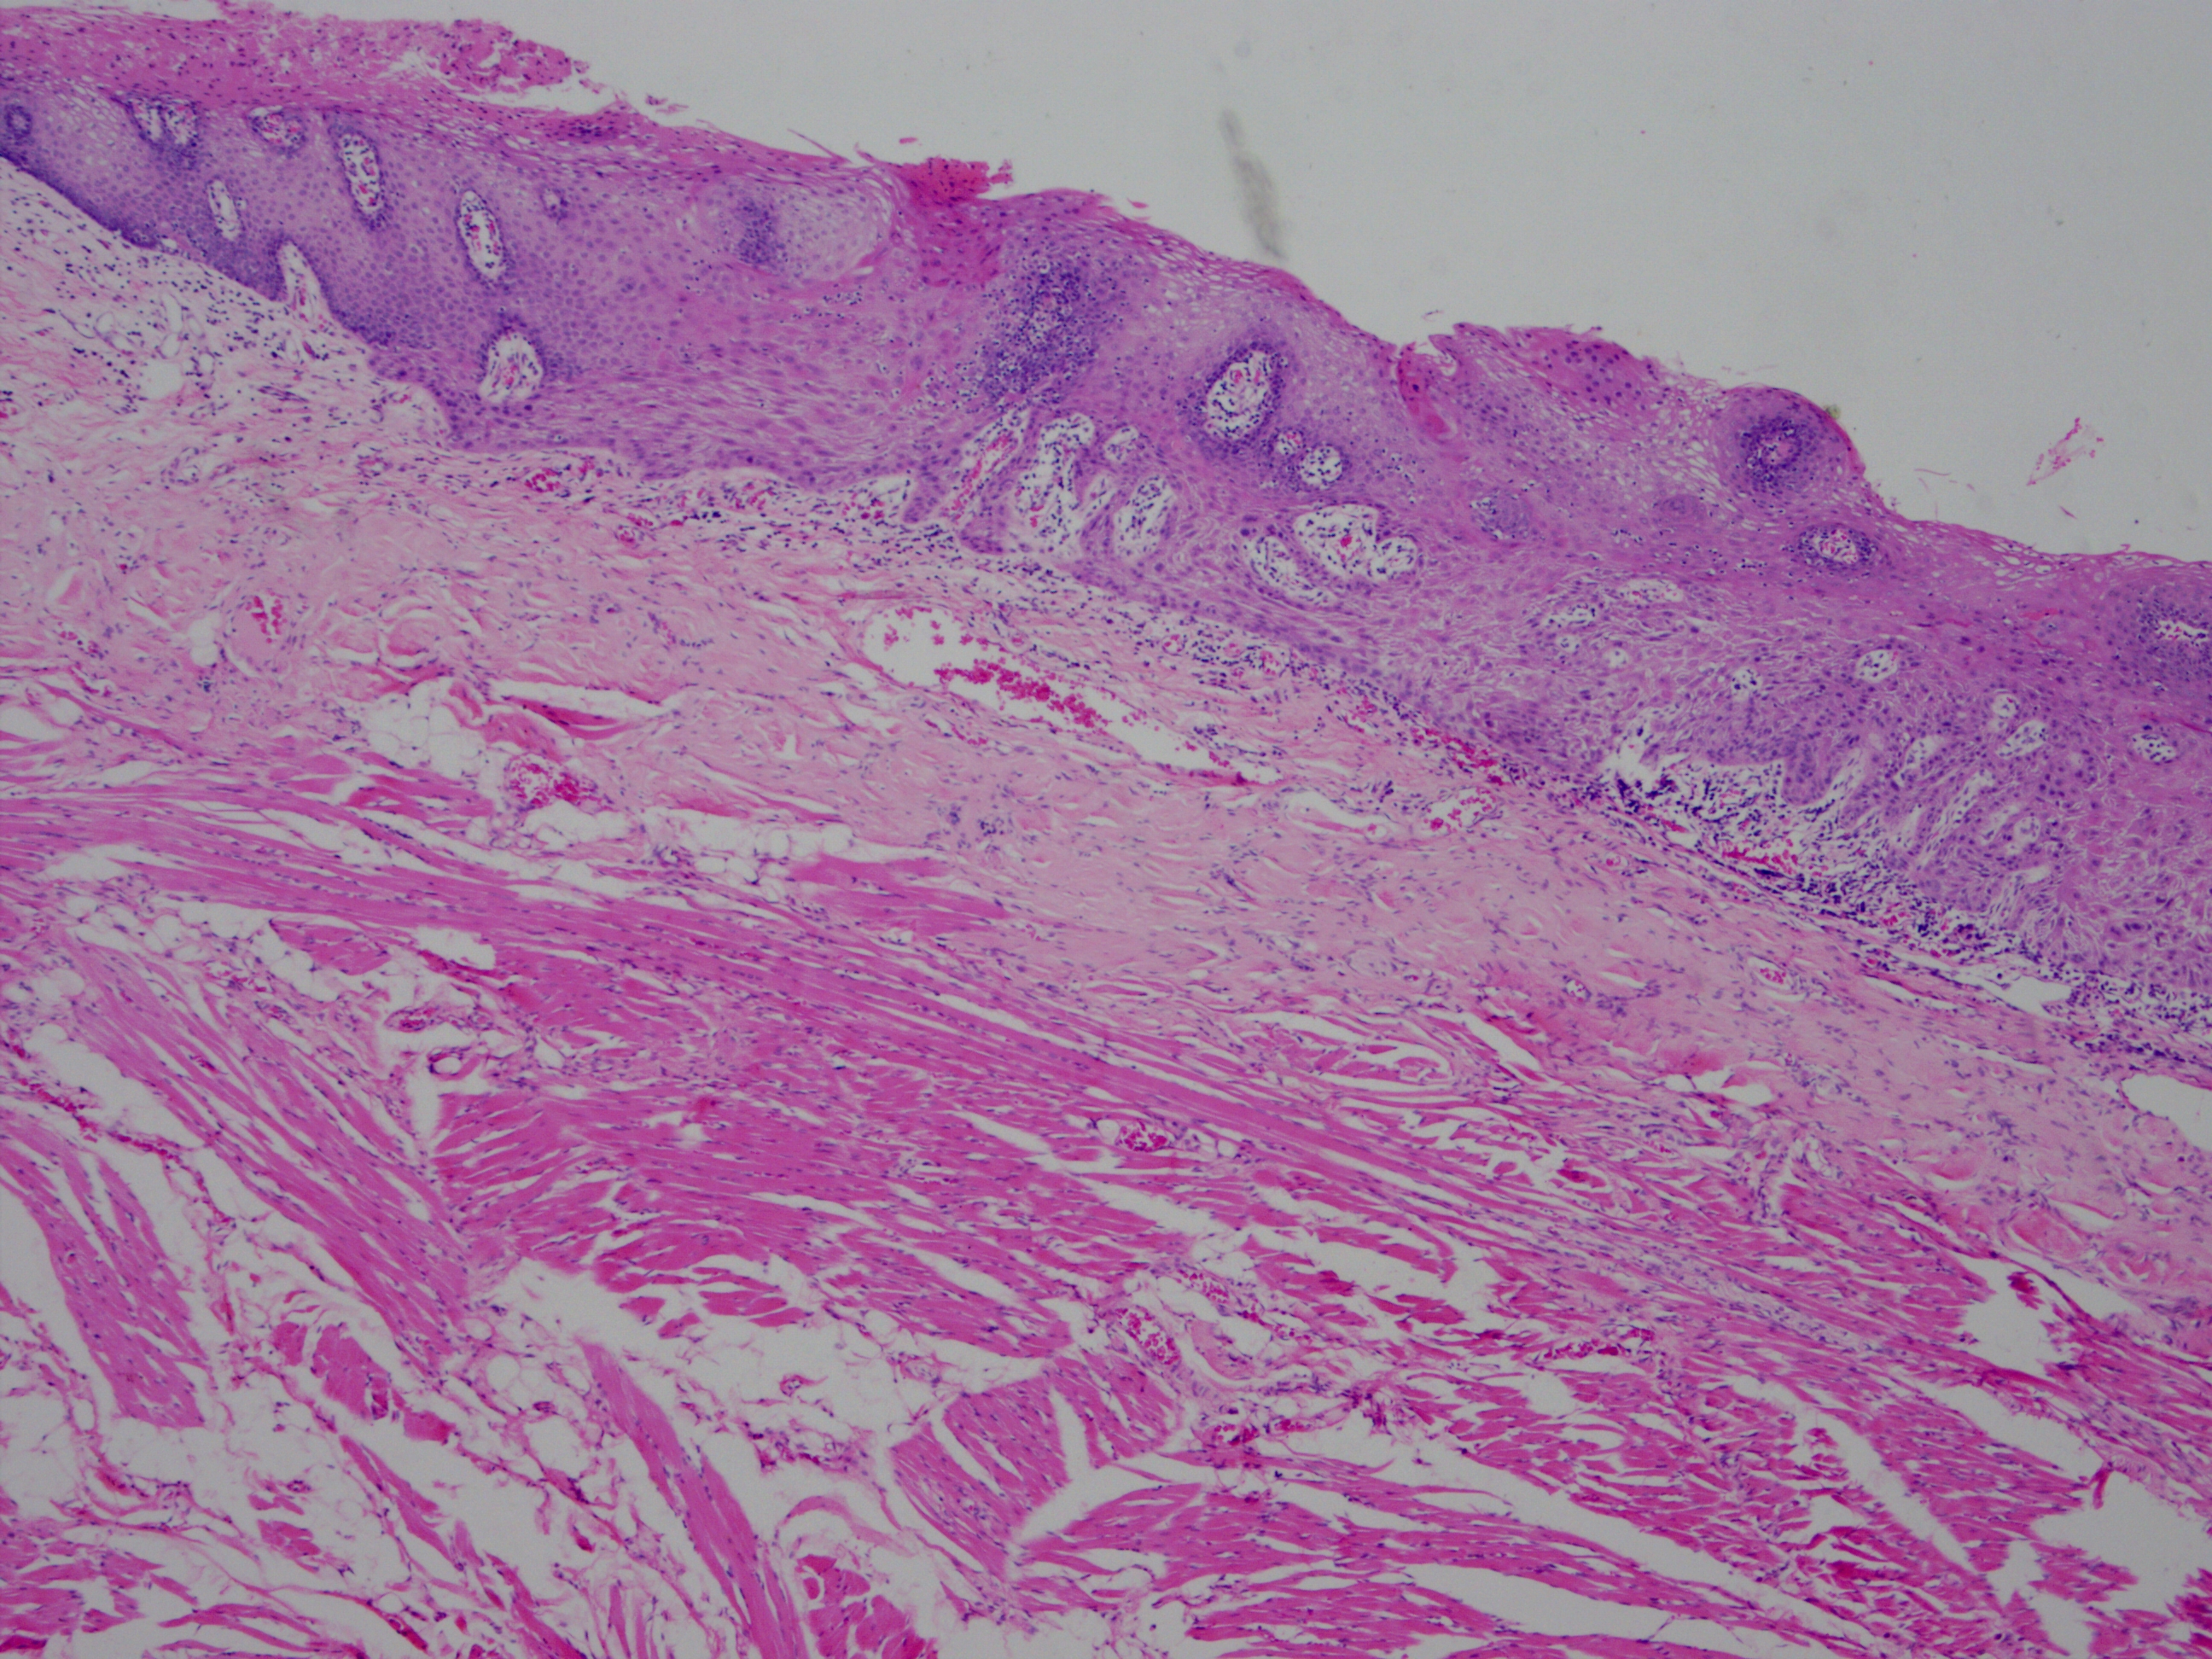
Image 1: H&E stain, 4x objective.
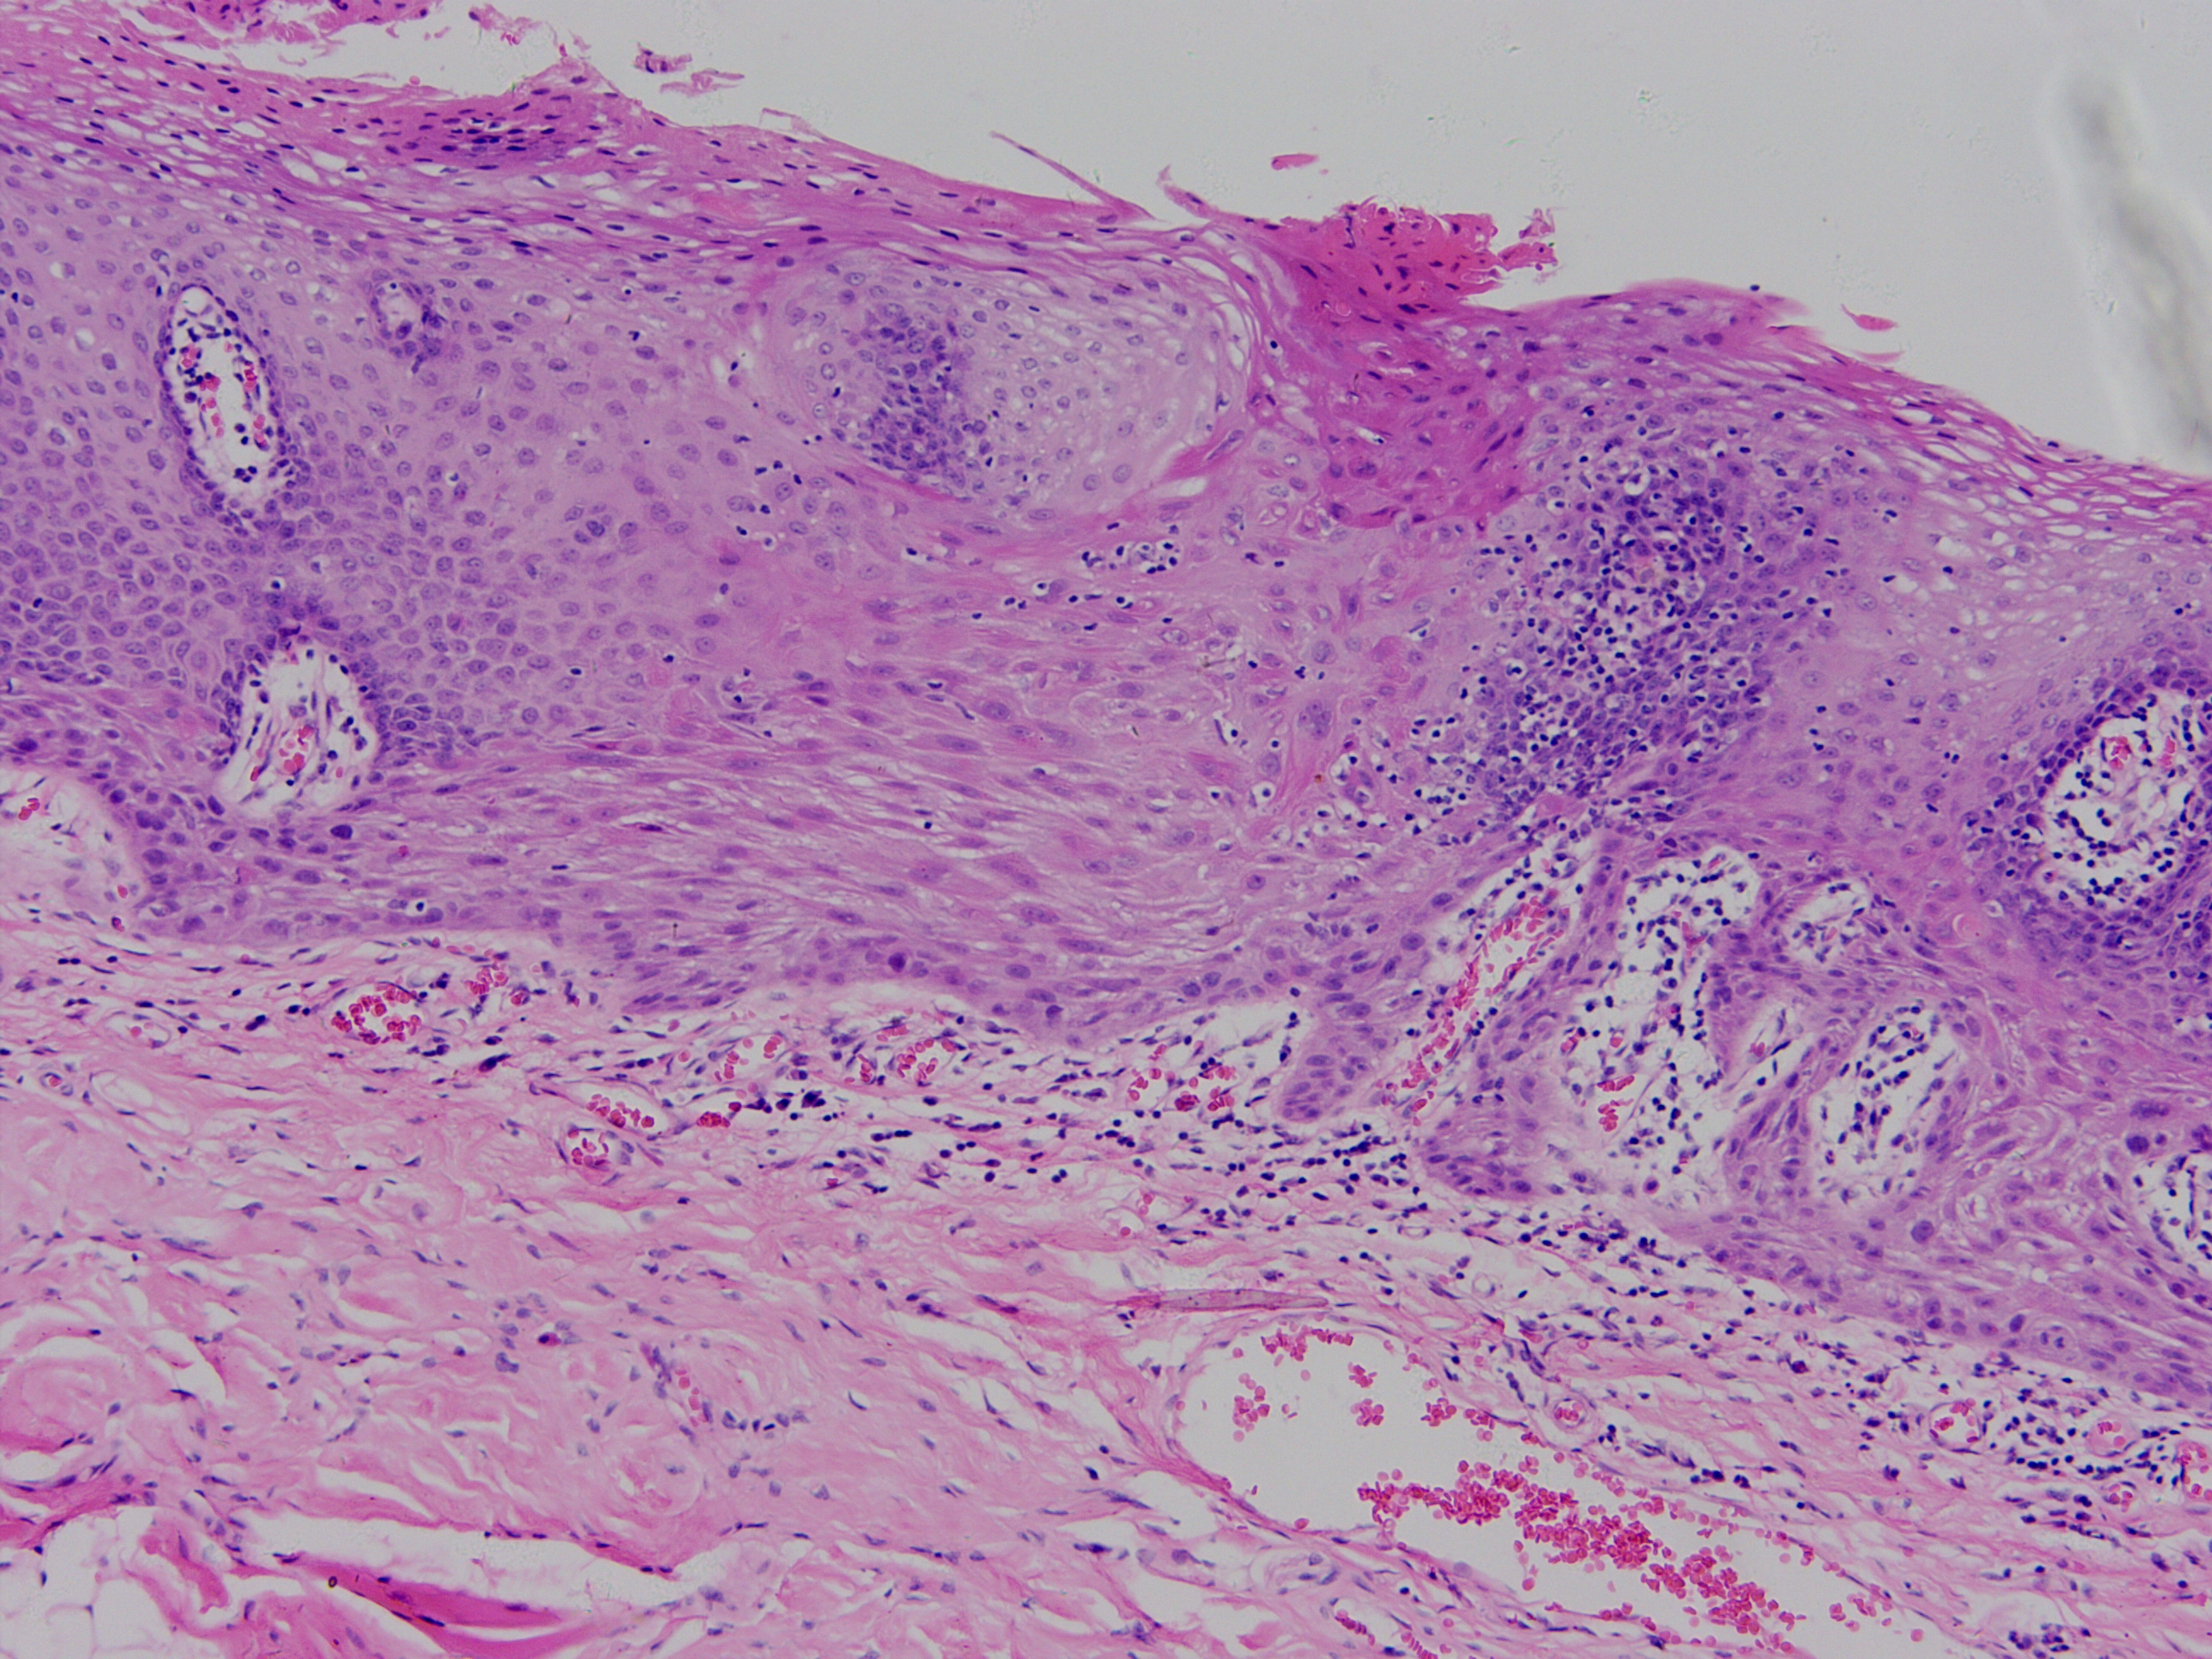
Image 2: H&E stain, 10x objective.
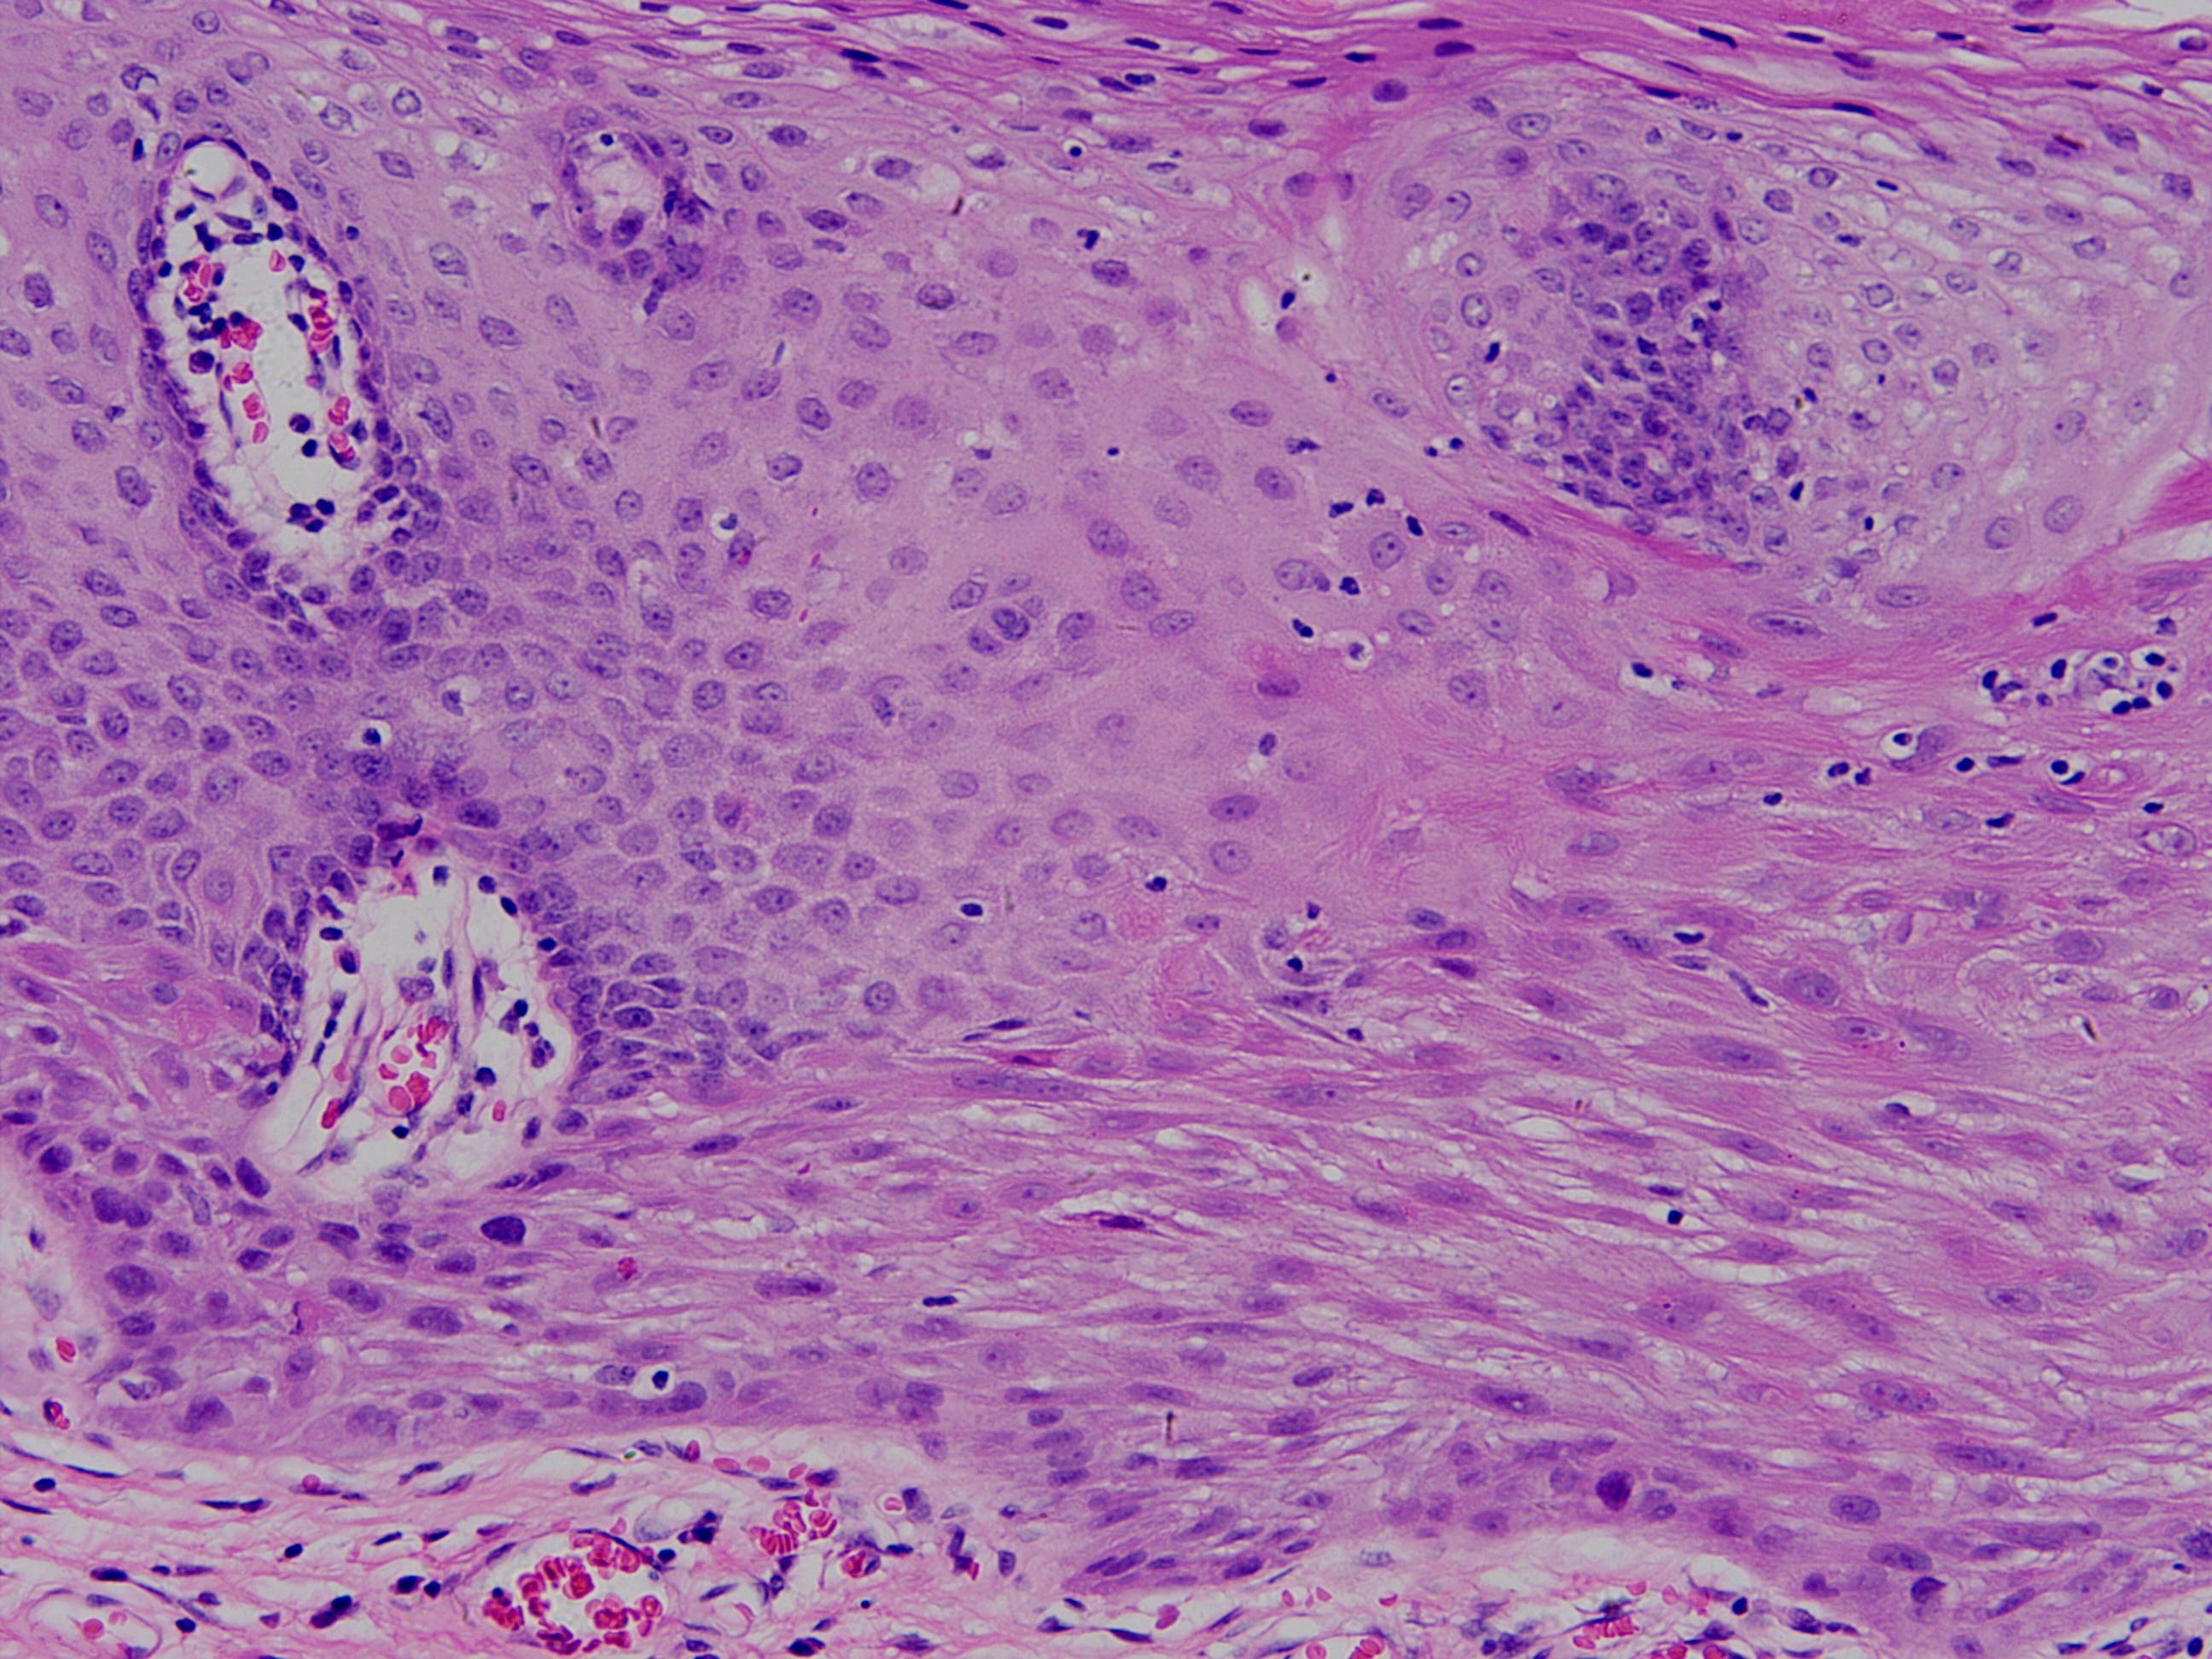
Image 3: H&E stain, 20x objective.
Formalin-fixed, paraffin-embedded tissue from the tongue, stained with H&E; three microscope photos from the tumor.
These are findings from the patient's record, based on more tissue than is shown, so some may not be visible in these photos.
Diagnosis: squamous cell carcinoma
Differentiation: well differentiated
Vascular invasion: not recorded
Perineural invasion: not recorded
Regional lymph node metastasis: not recorded
Resection margin: clear of tumor